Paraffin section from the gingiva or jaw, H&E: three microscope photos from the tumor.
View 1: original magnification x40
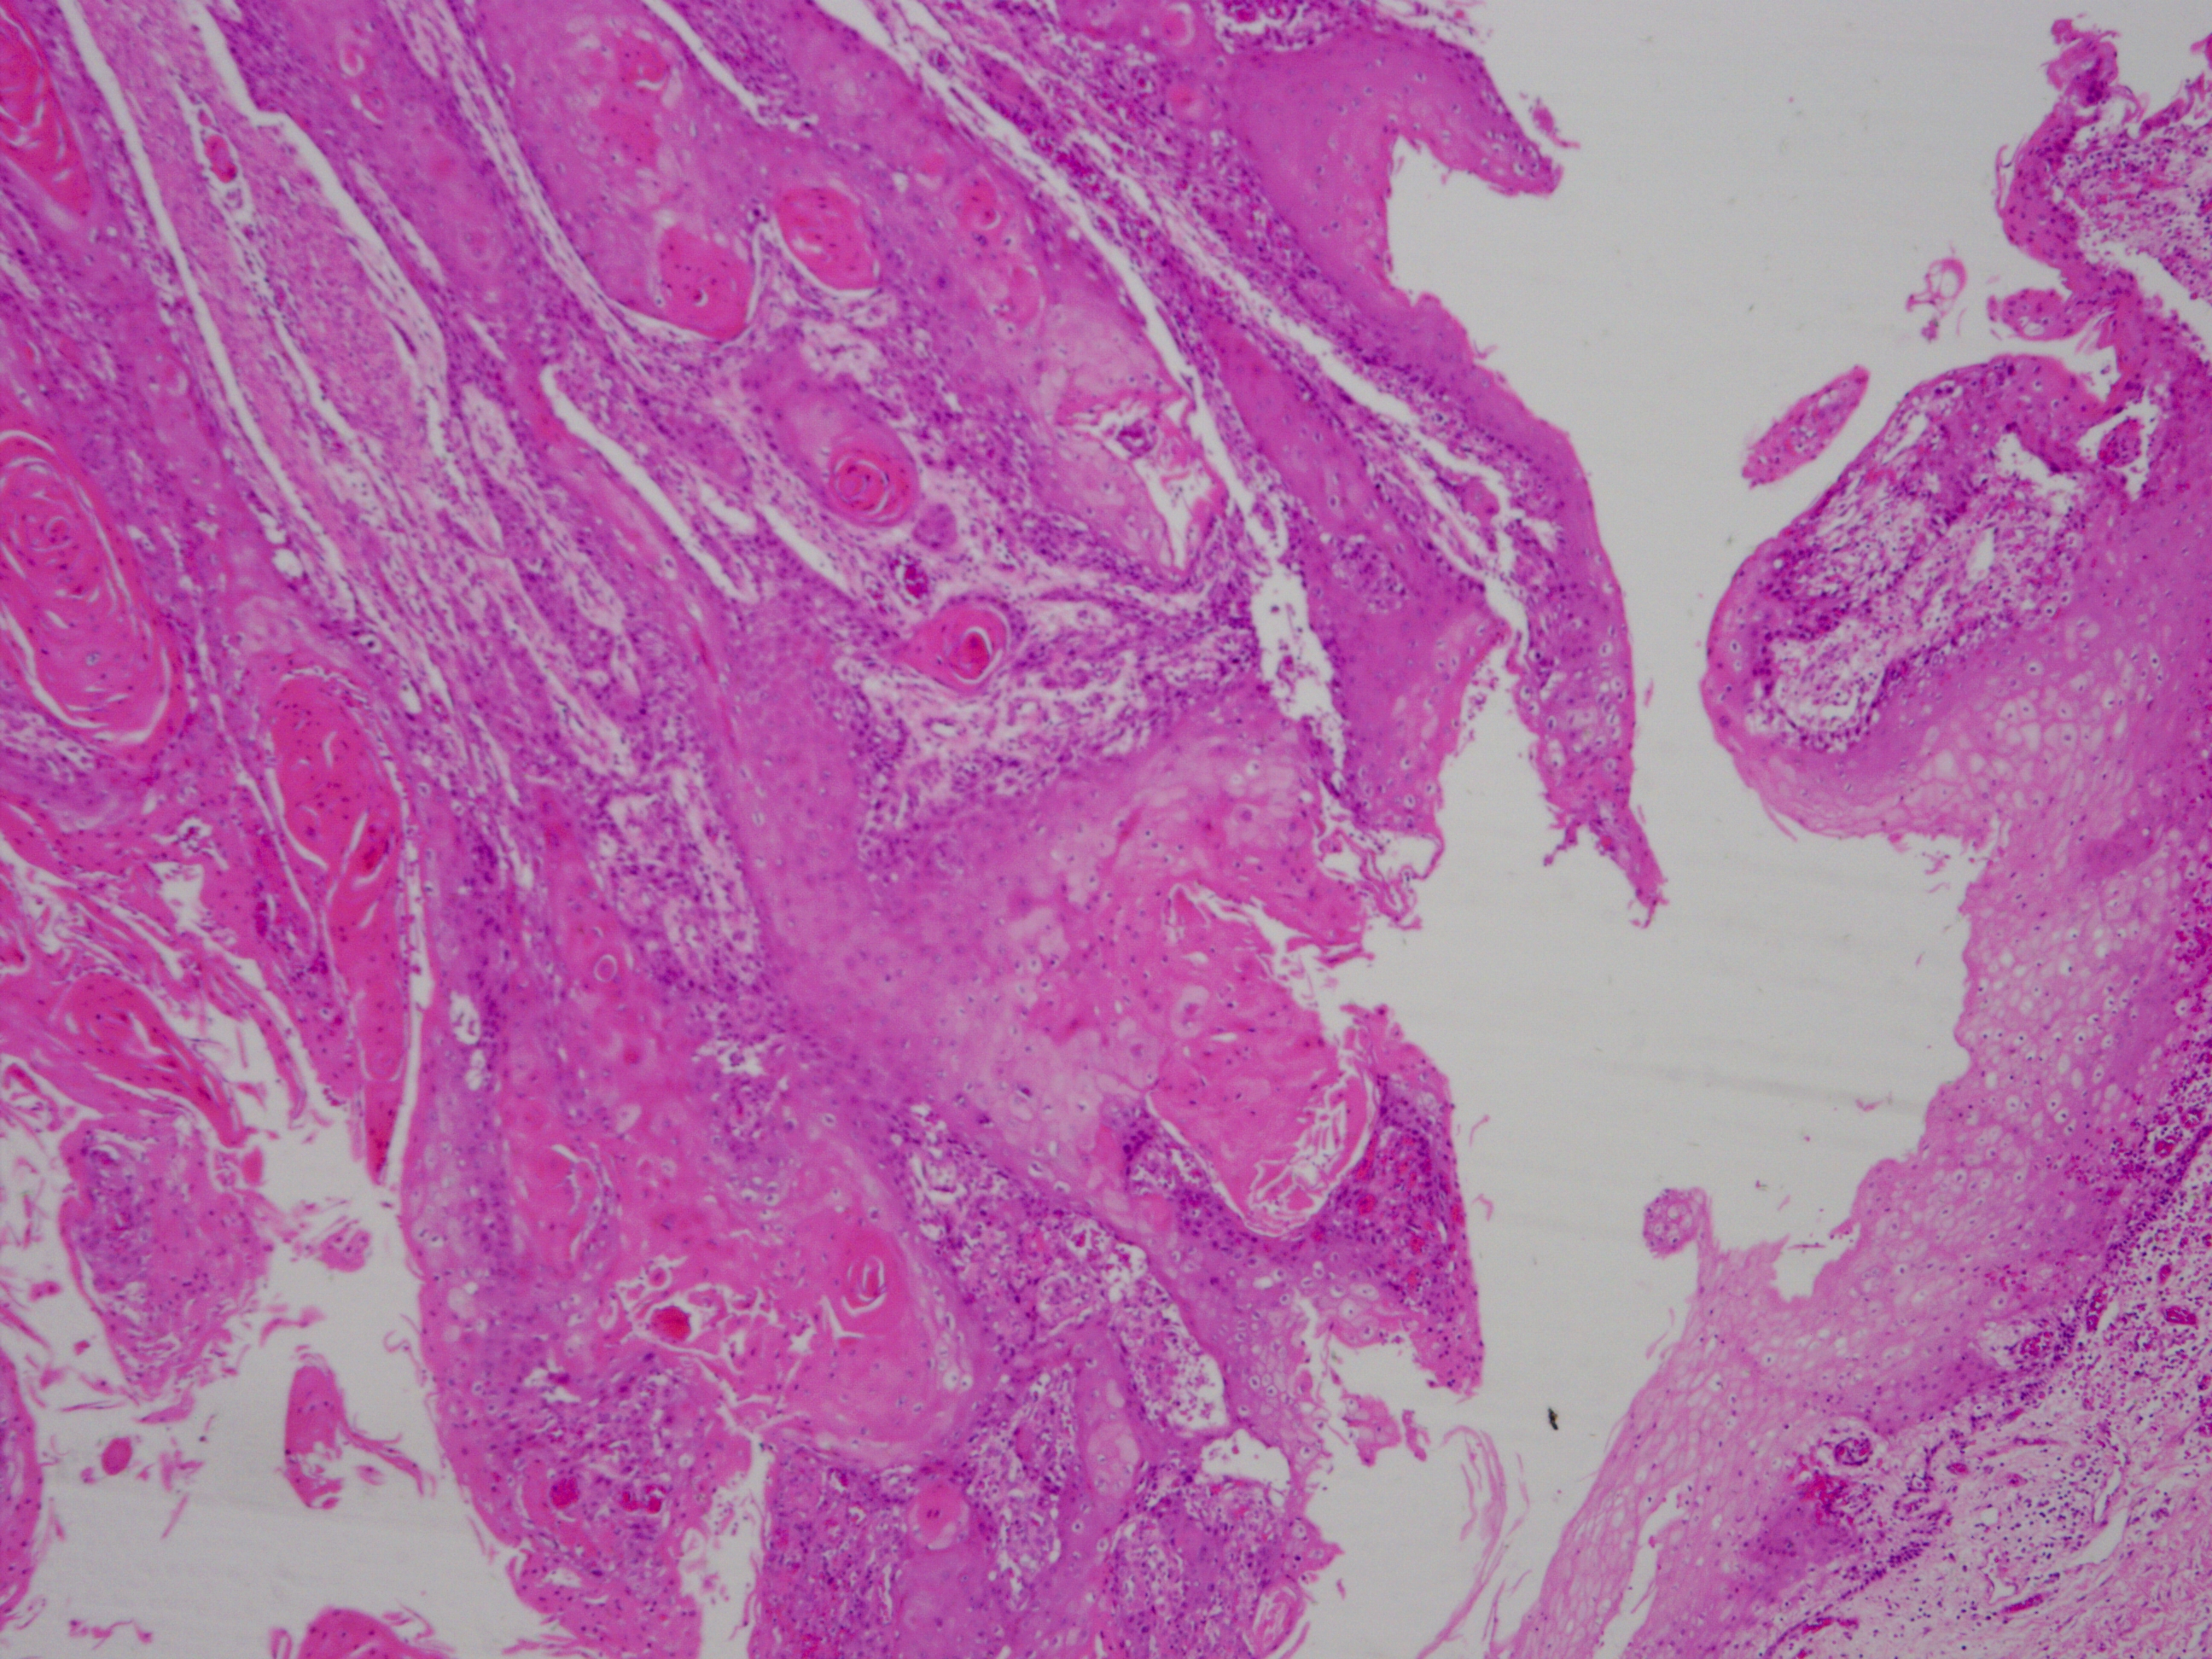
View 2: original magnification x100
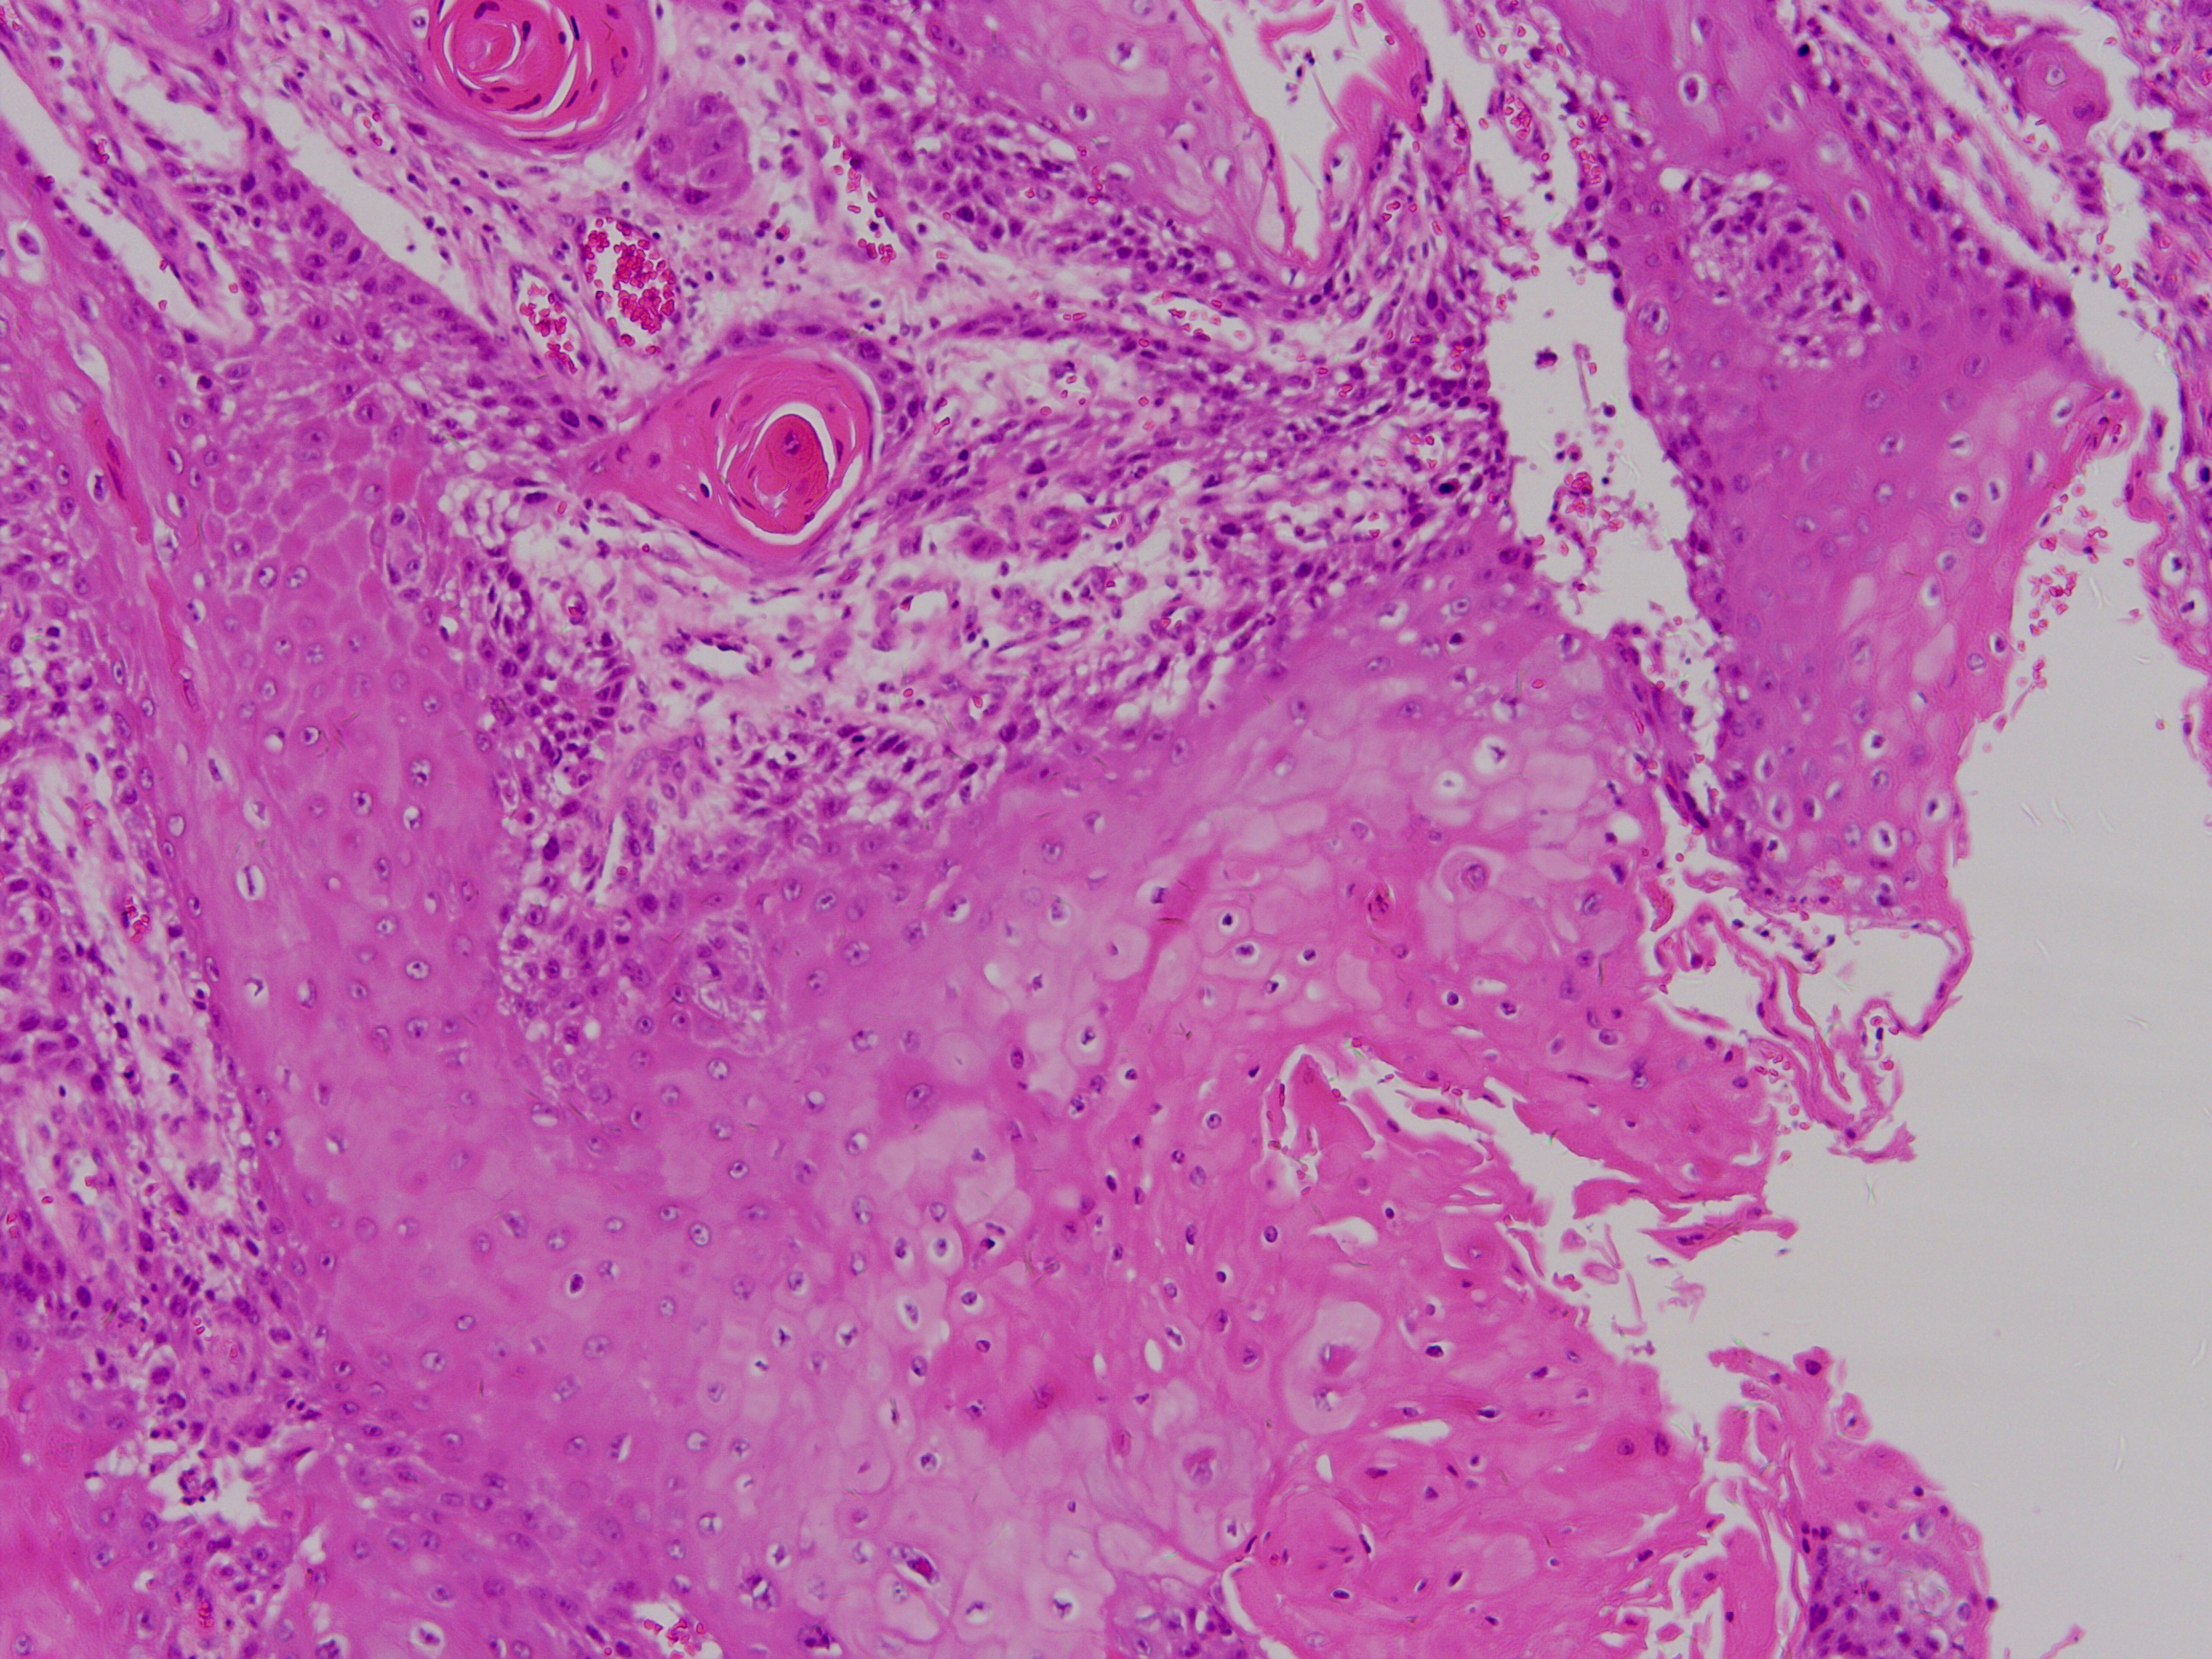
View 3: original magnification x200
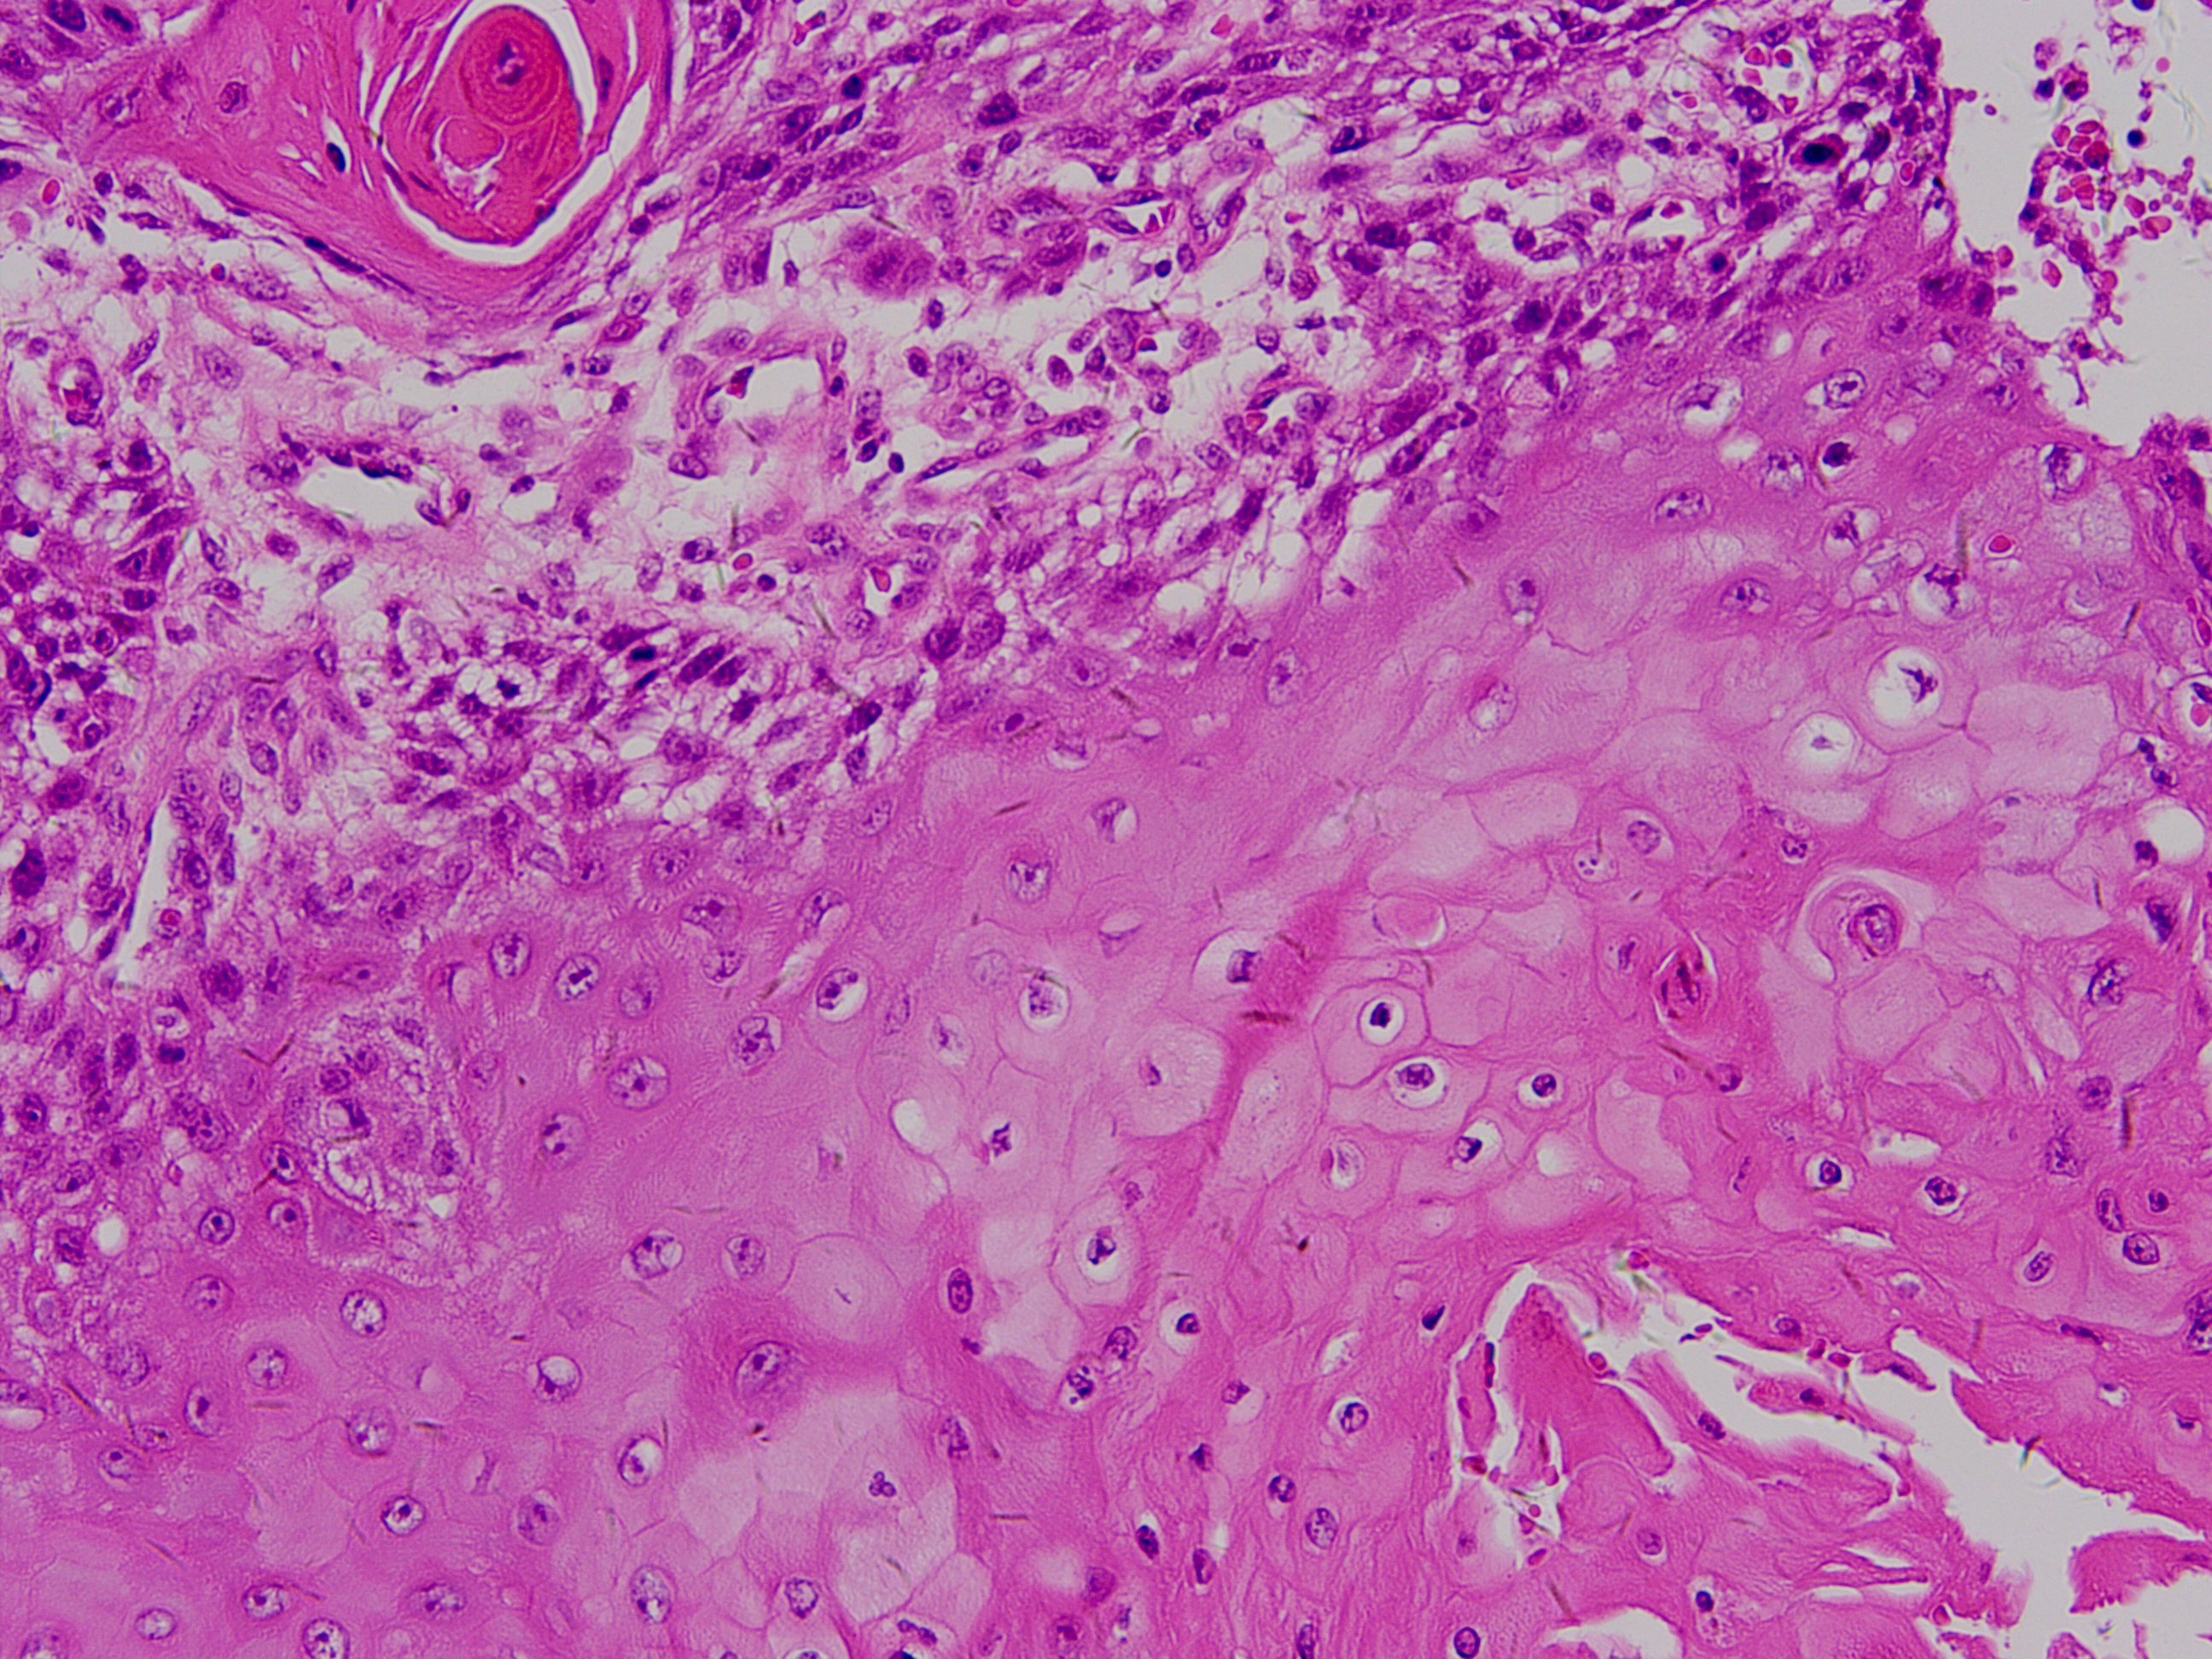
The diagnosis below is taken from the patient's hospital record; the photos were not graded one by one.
The patient's tumor was reported as moderately differentiated squamous cell carcinoma of the gingiva or jaw.